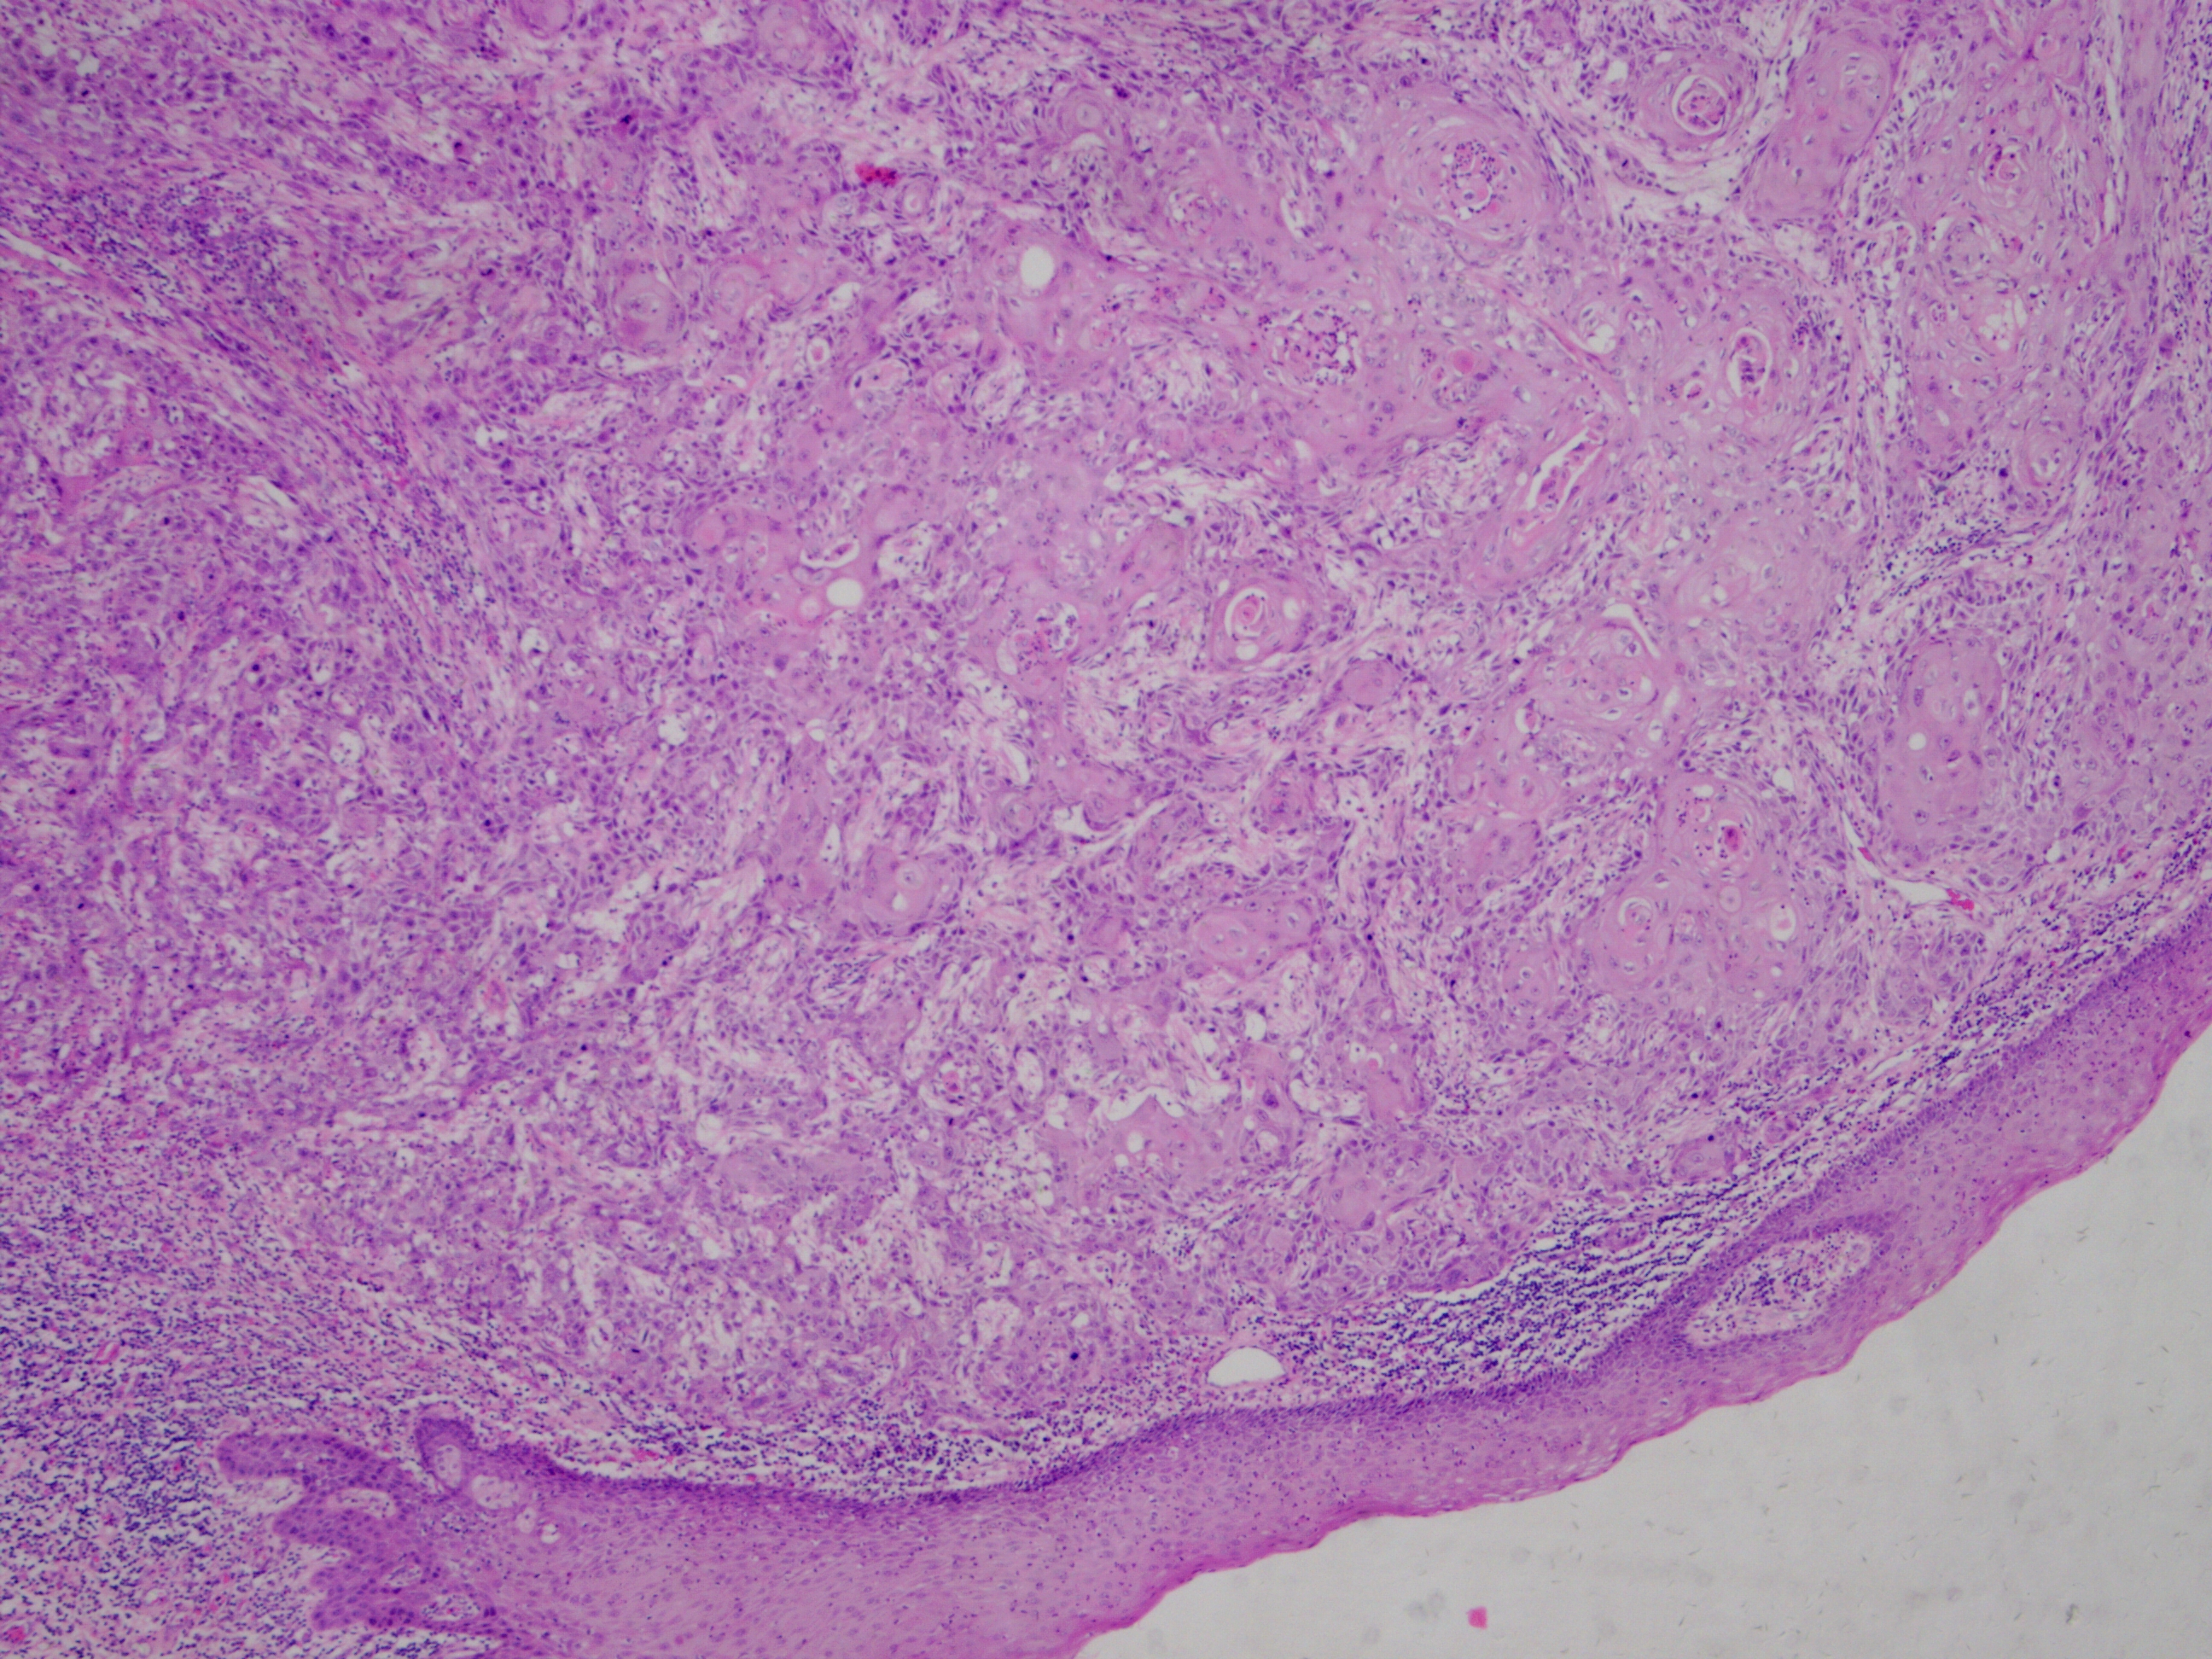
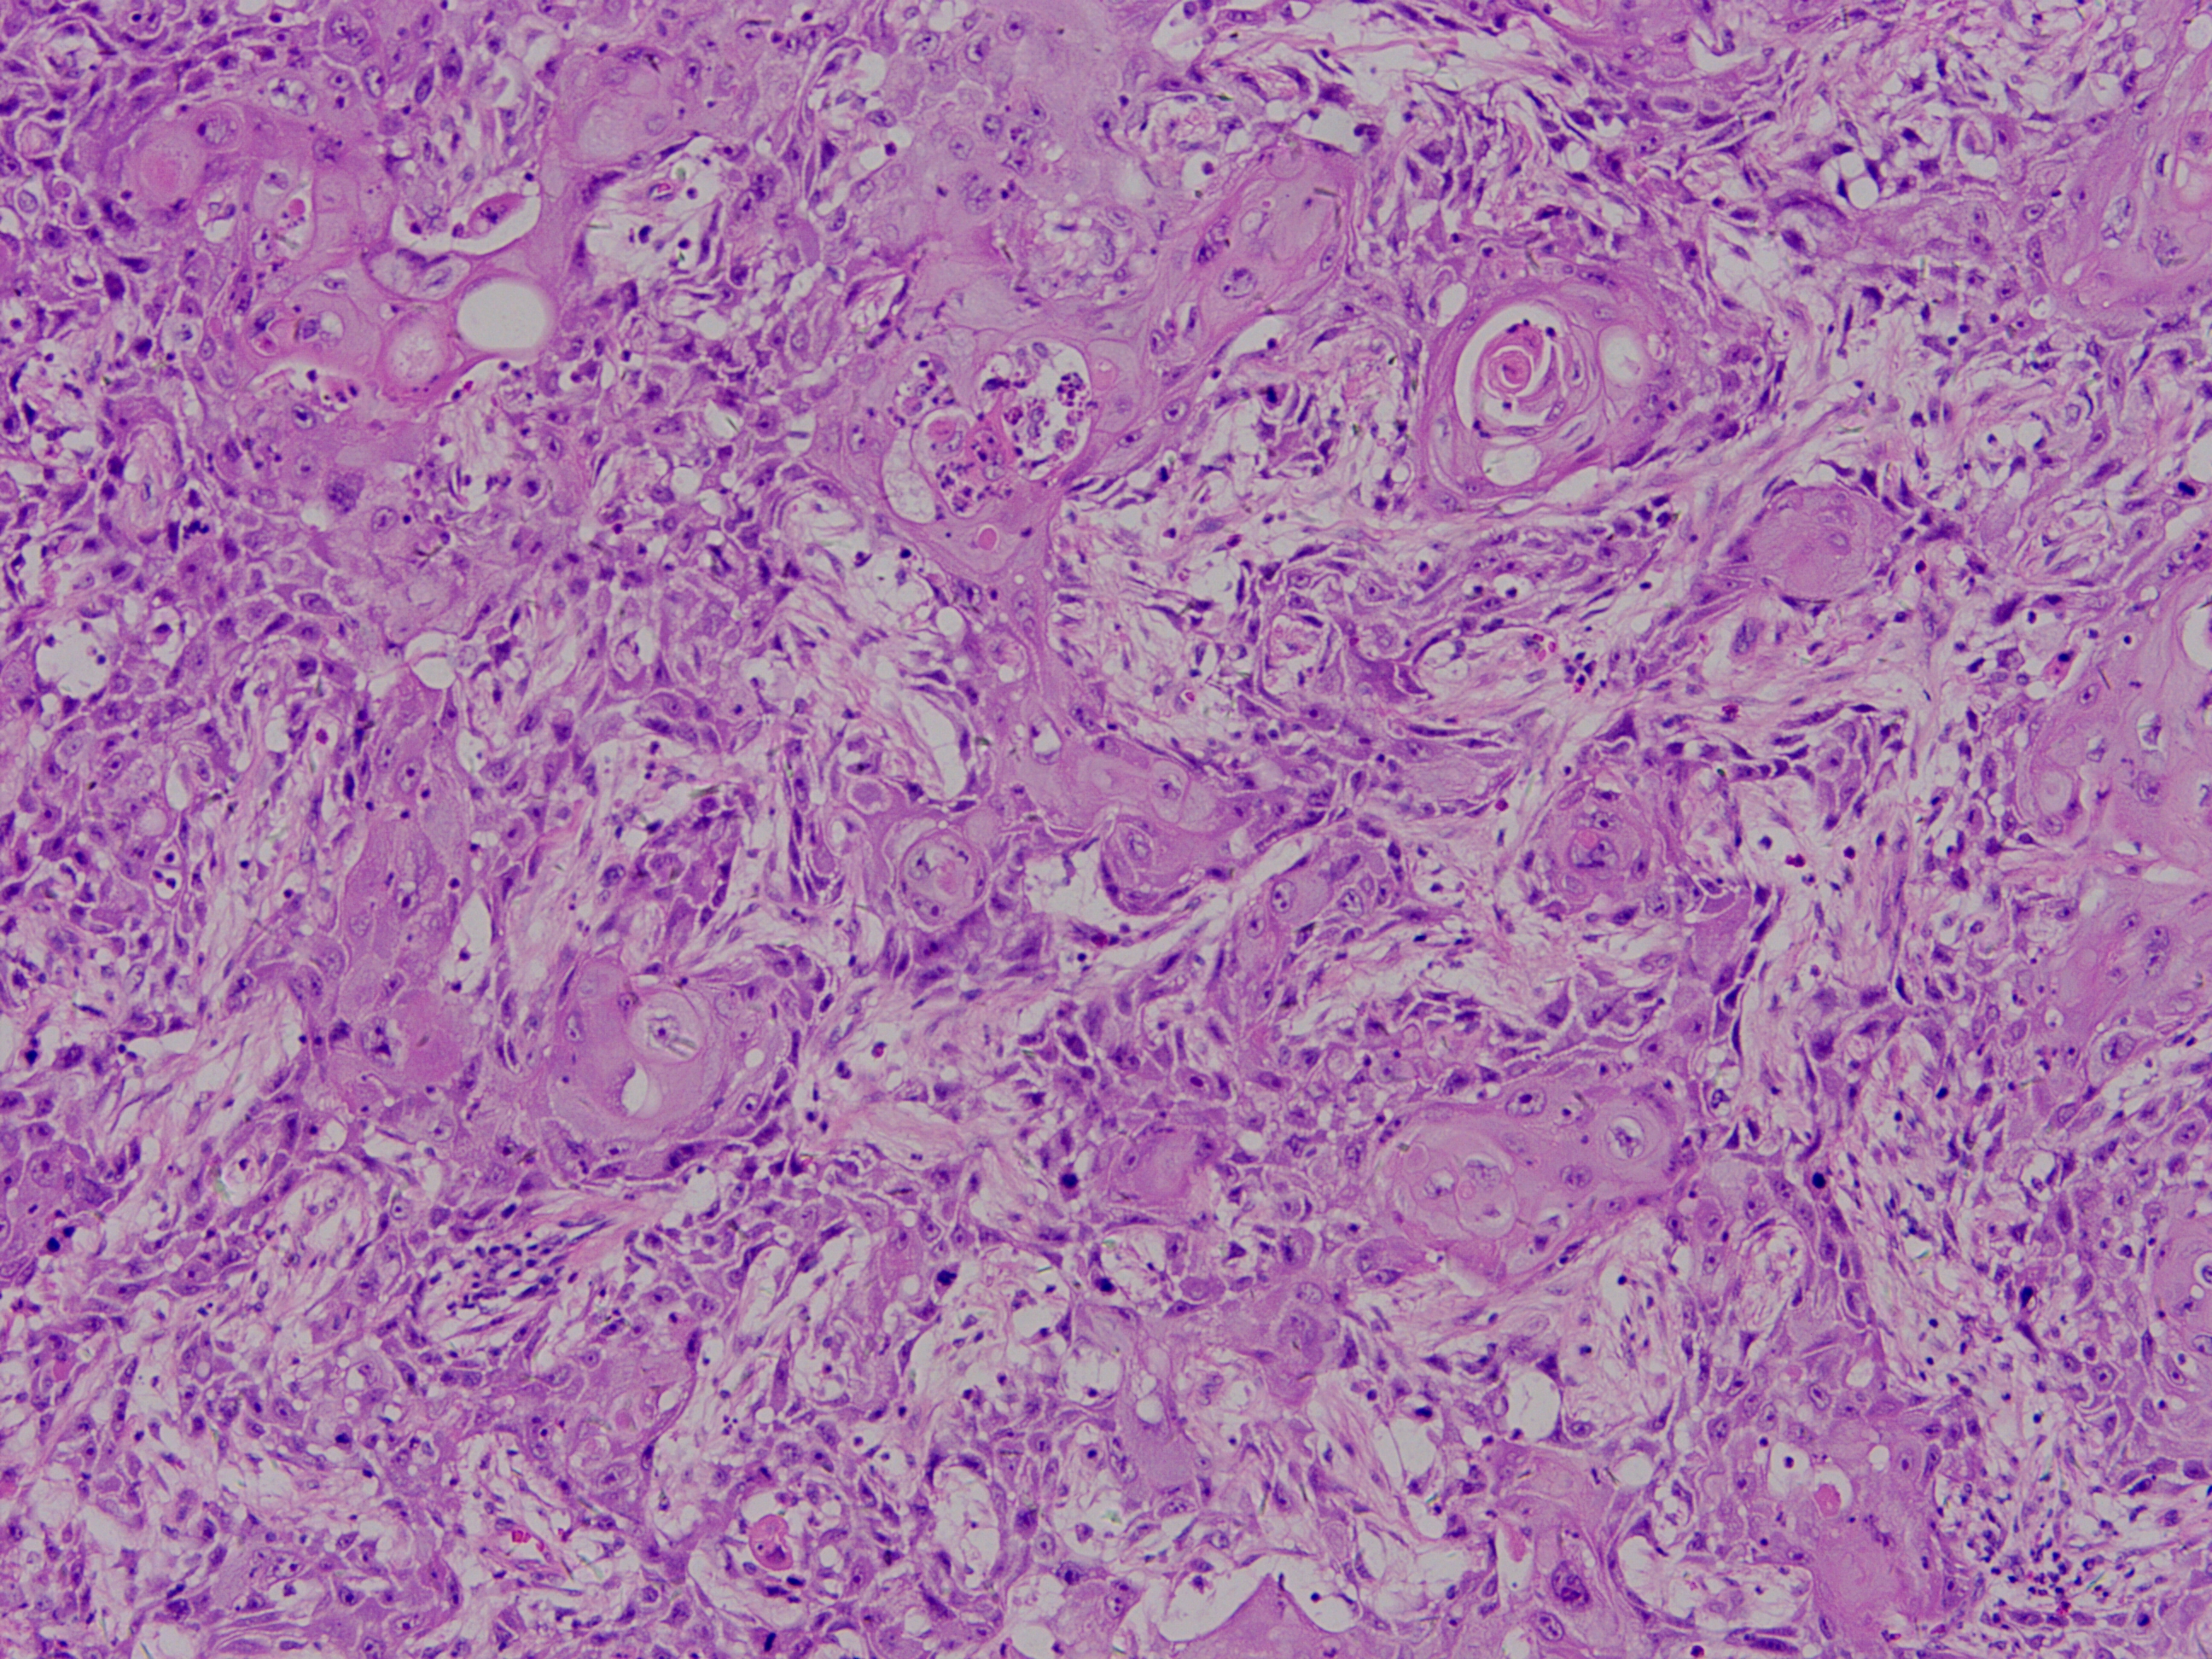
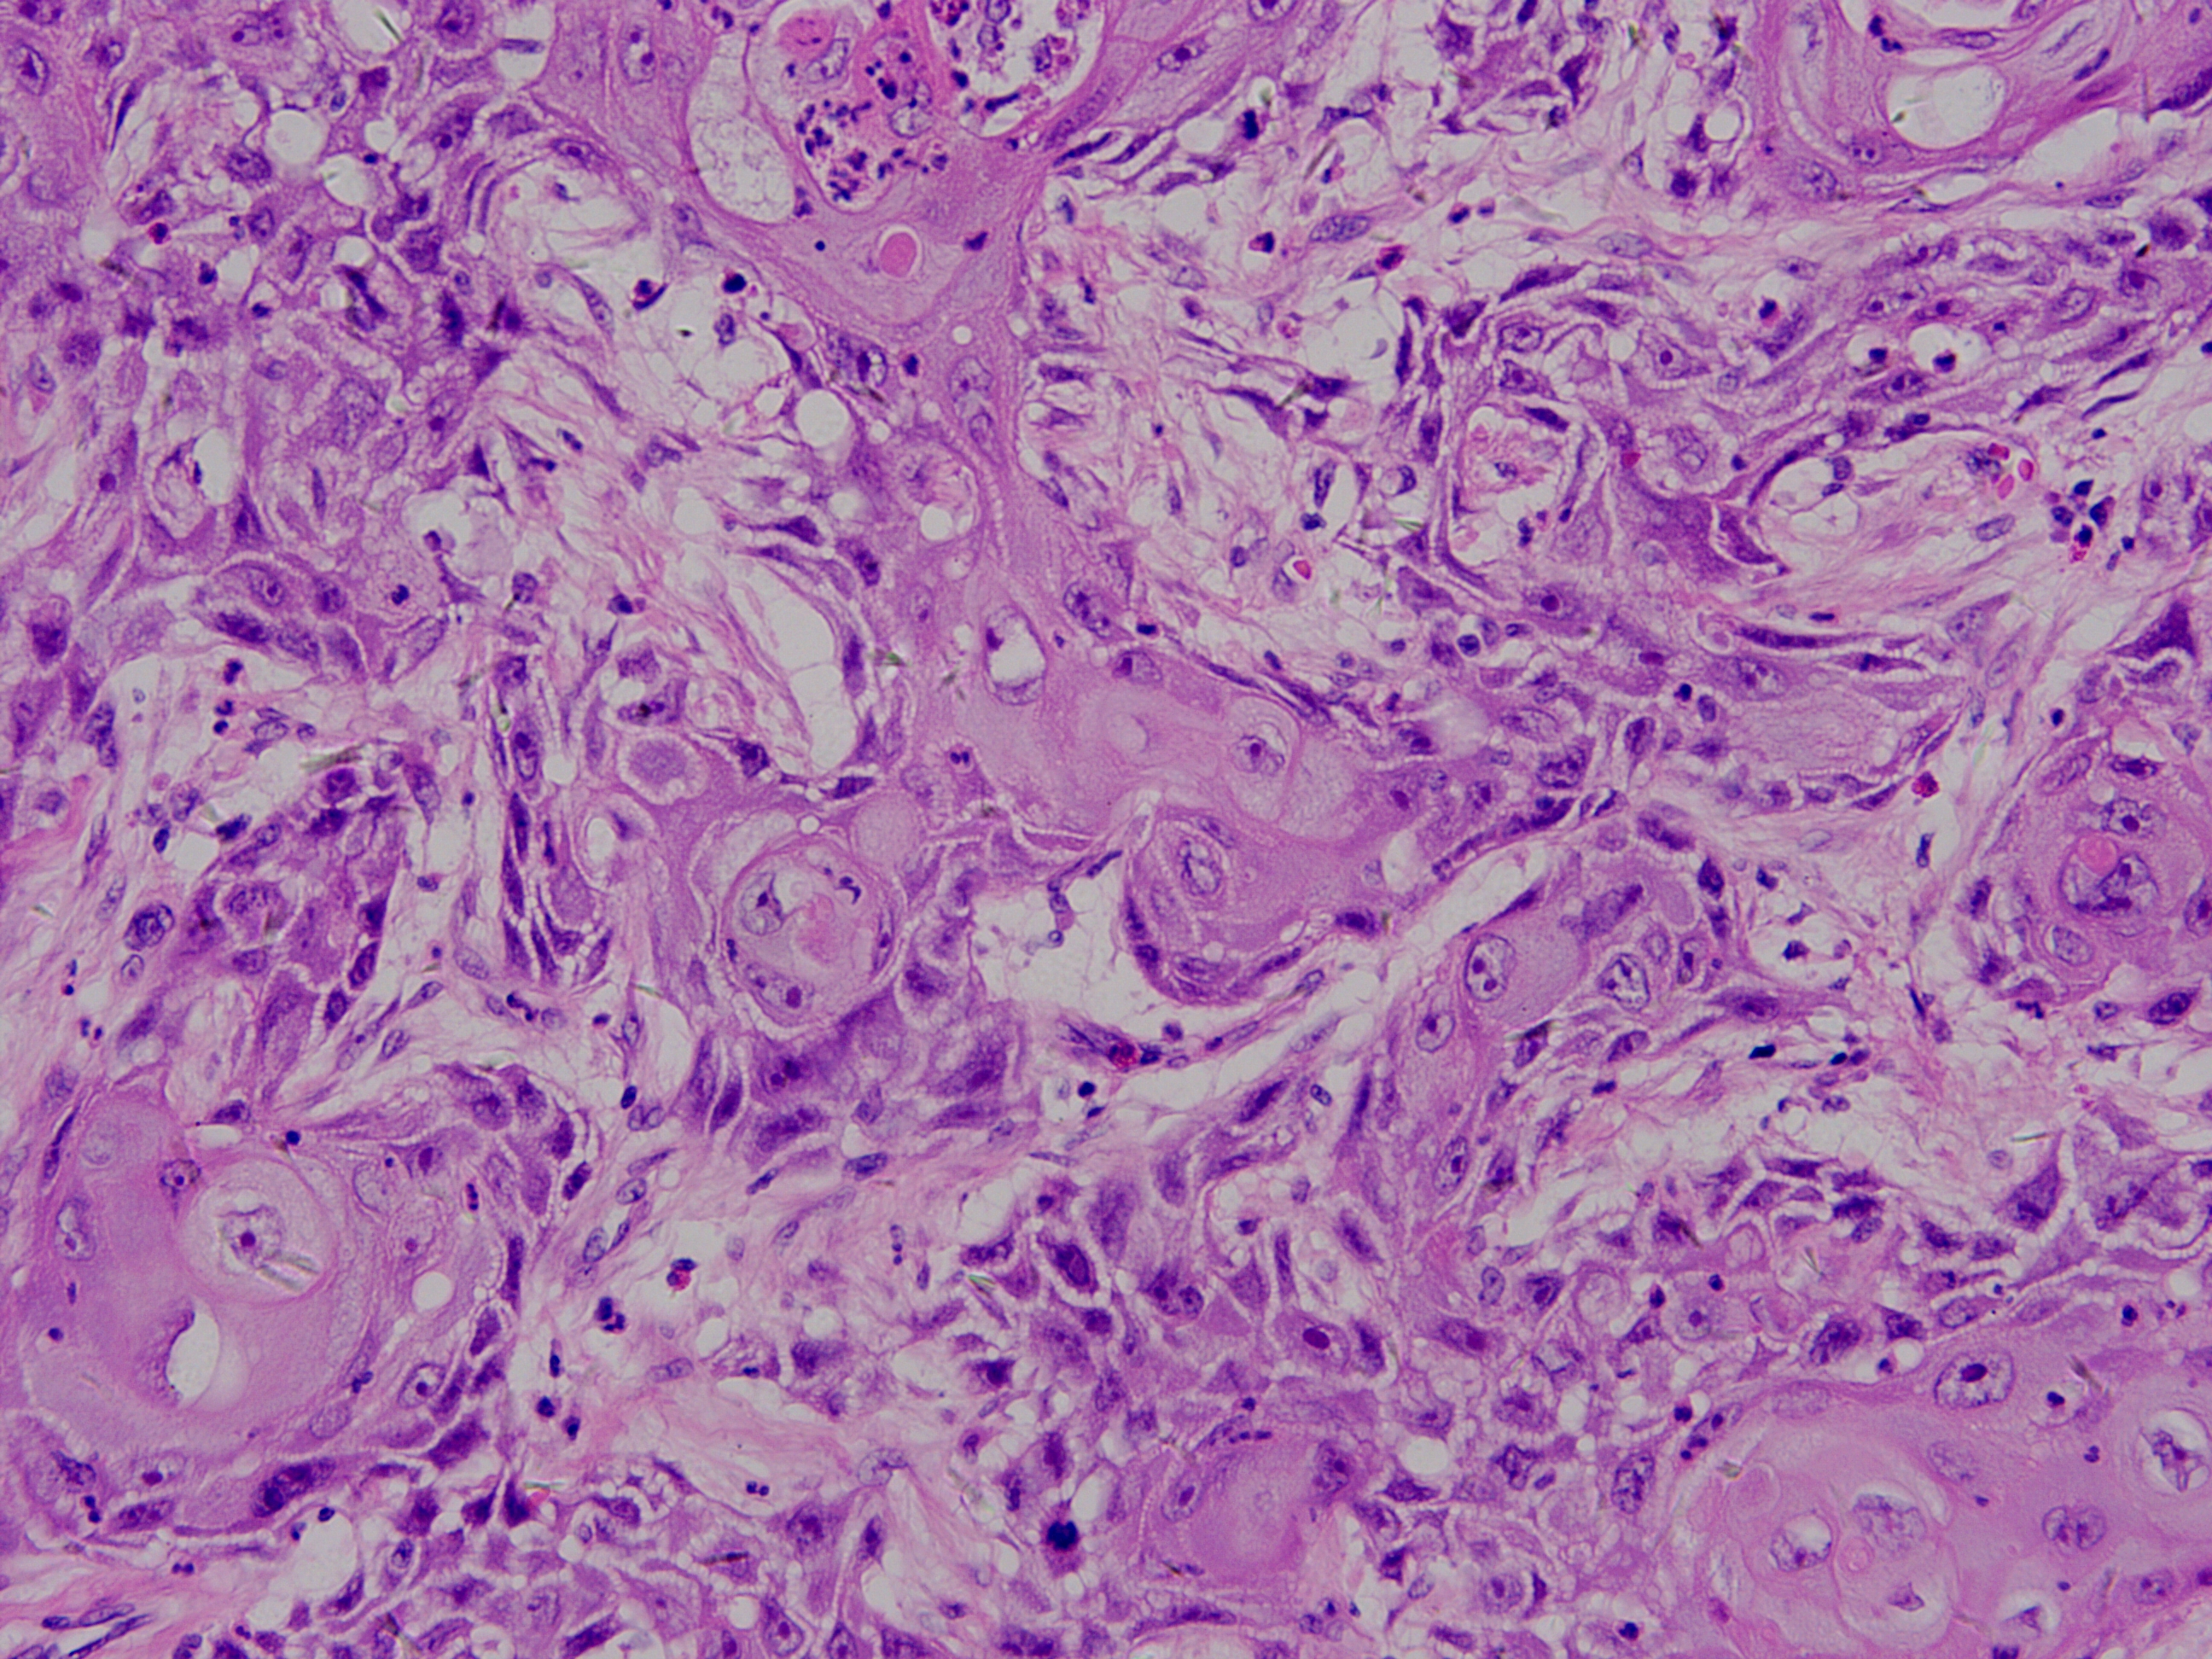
Light microscopy, hematoxylin and eosin stain, tissue from the gingiva or jaw. In view is the tumor using 4x, 10x and 20x objectives, in that order.
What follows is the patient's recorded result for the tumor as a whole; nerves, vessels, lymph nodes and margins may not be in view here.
The tumor was diagnosed as squamous cell carcinoma (SCC), moderately differentiated. Recorded findings include regional lymph node metastasis. There is no record of intravascular tumor emboli or perineural invasion. The surgical margin was negative.